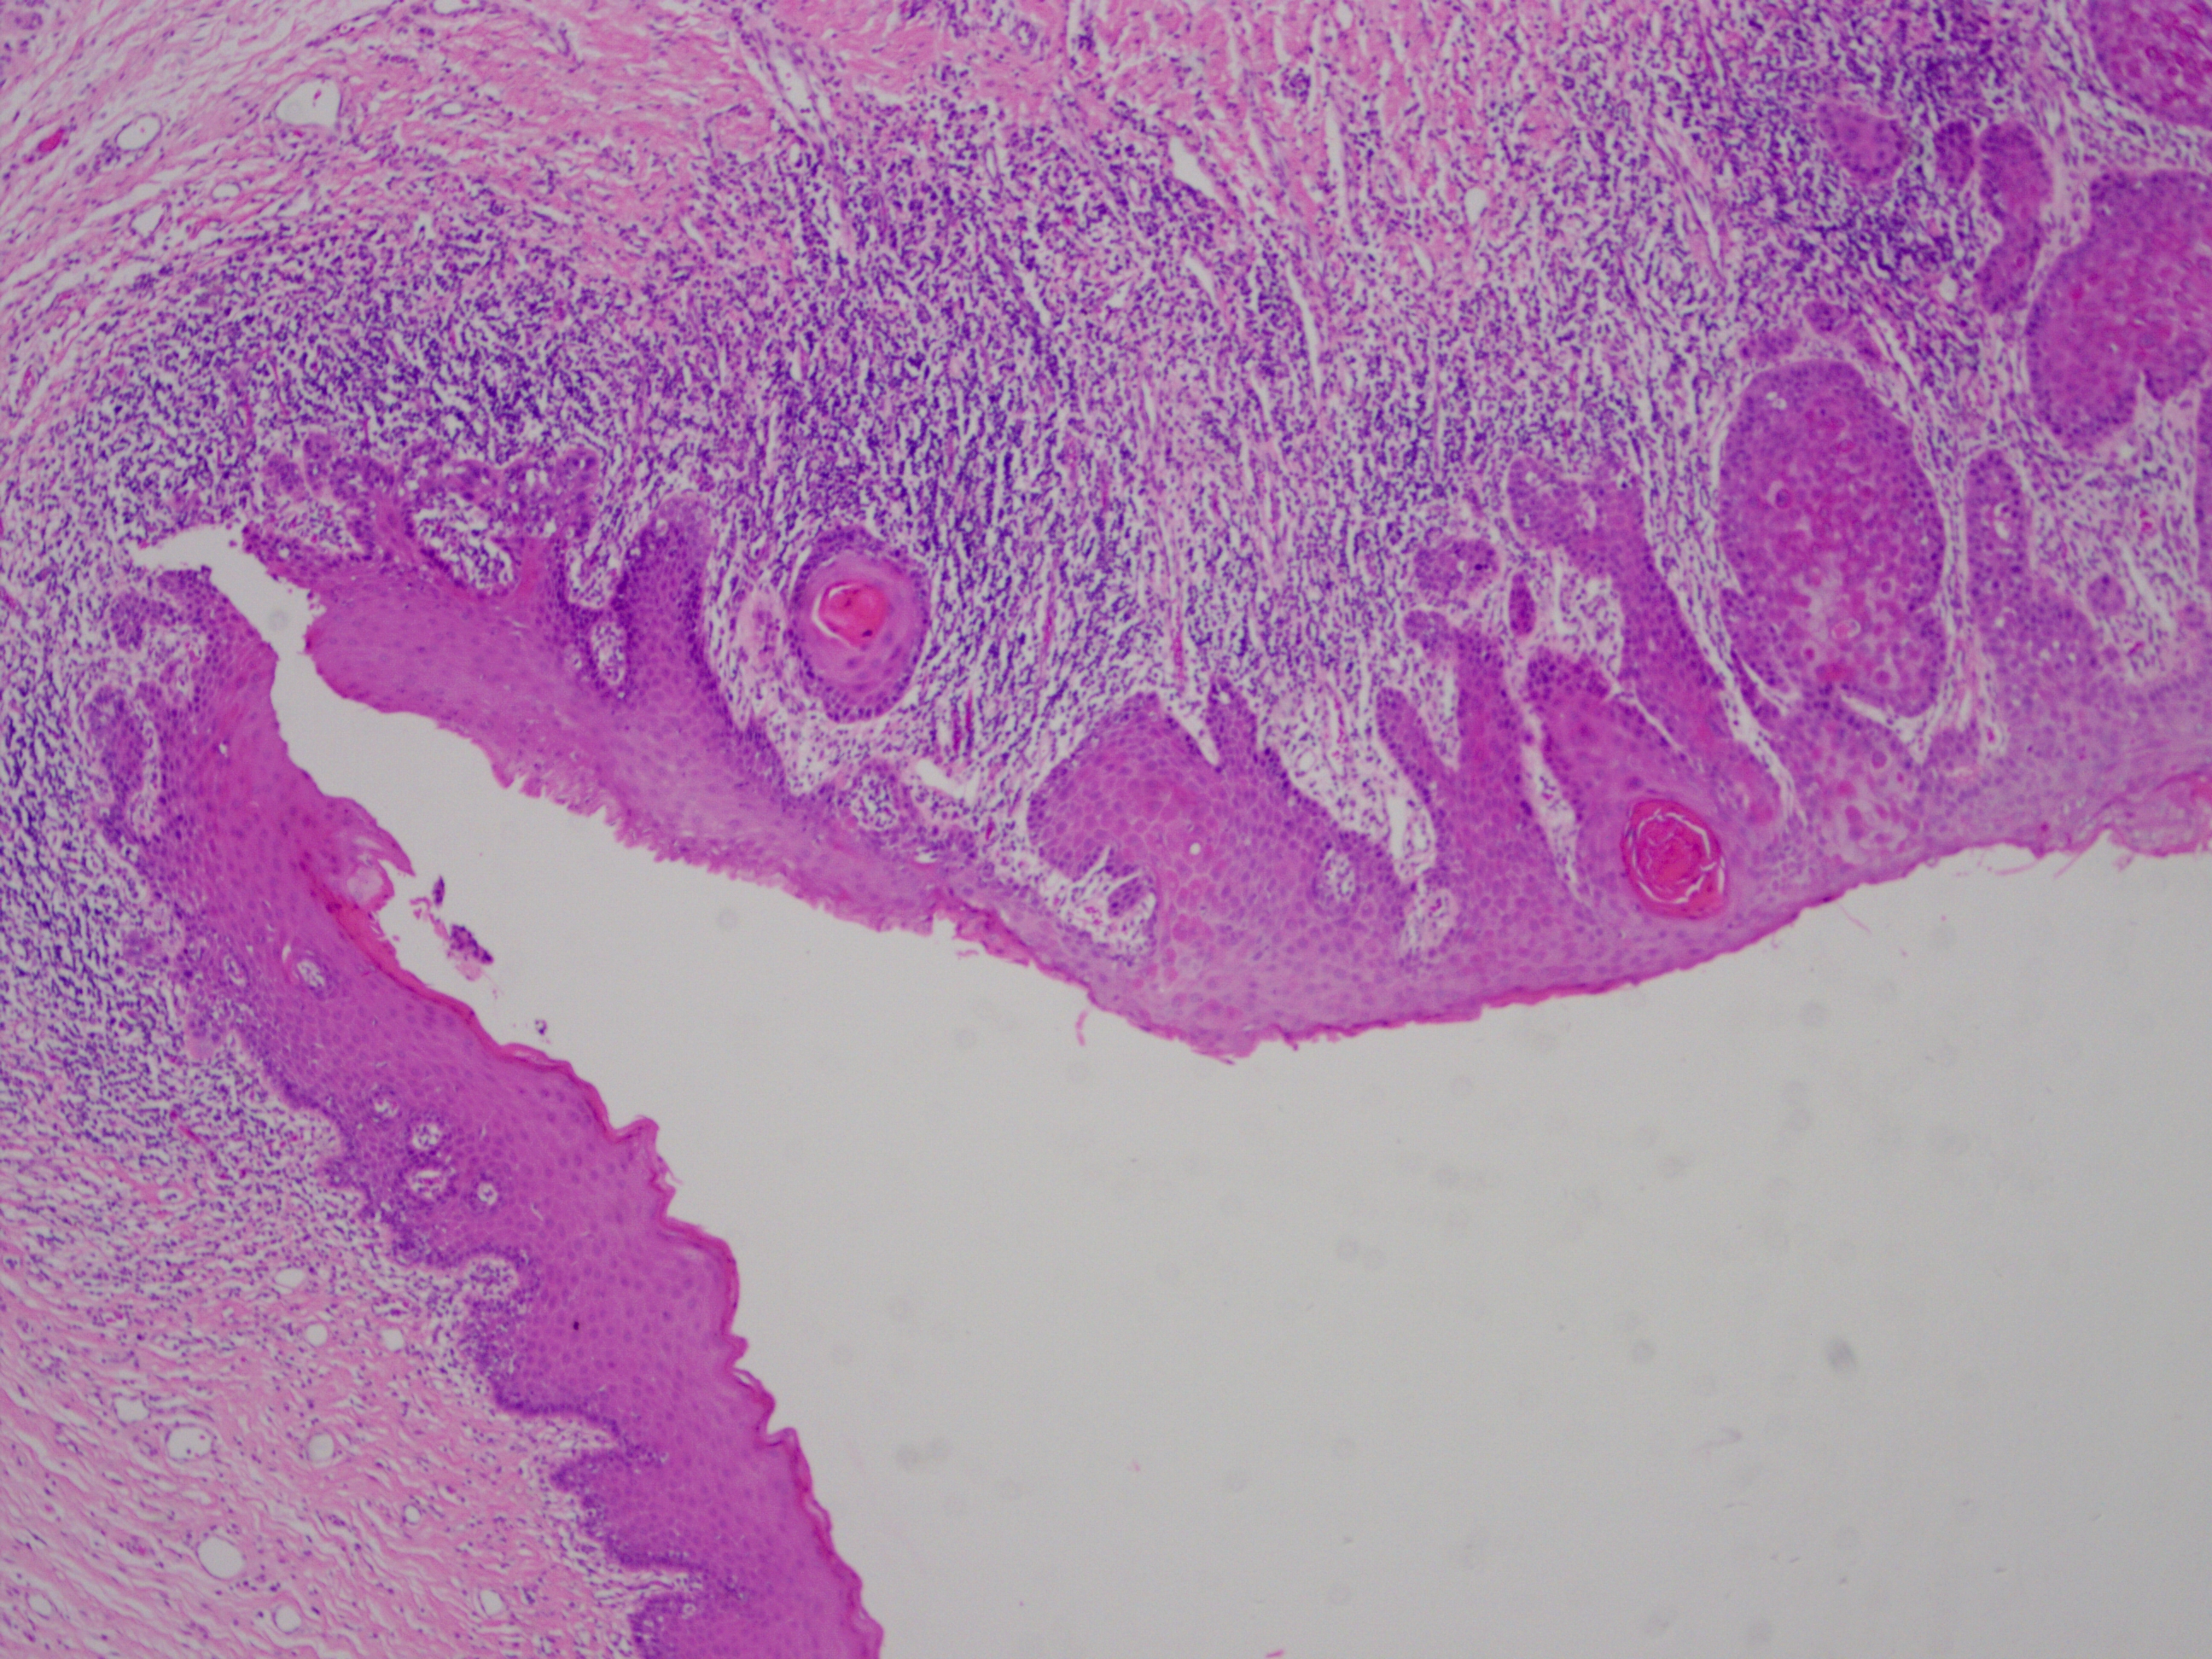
Above: 4x objective.
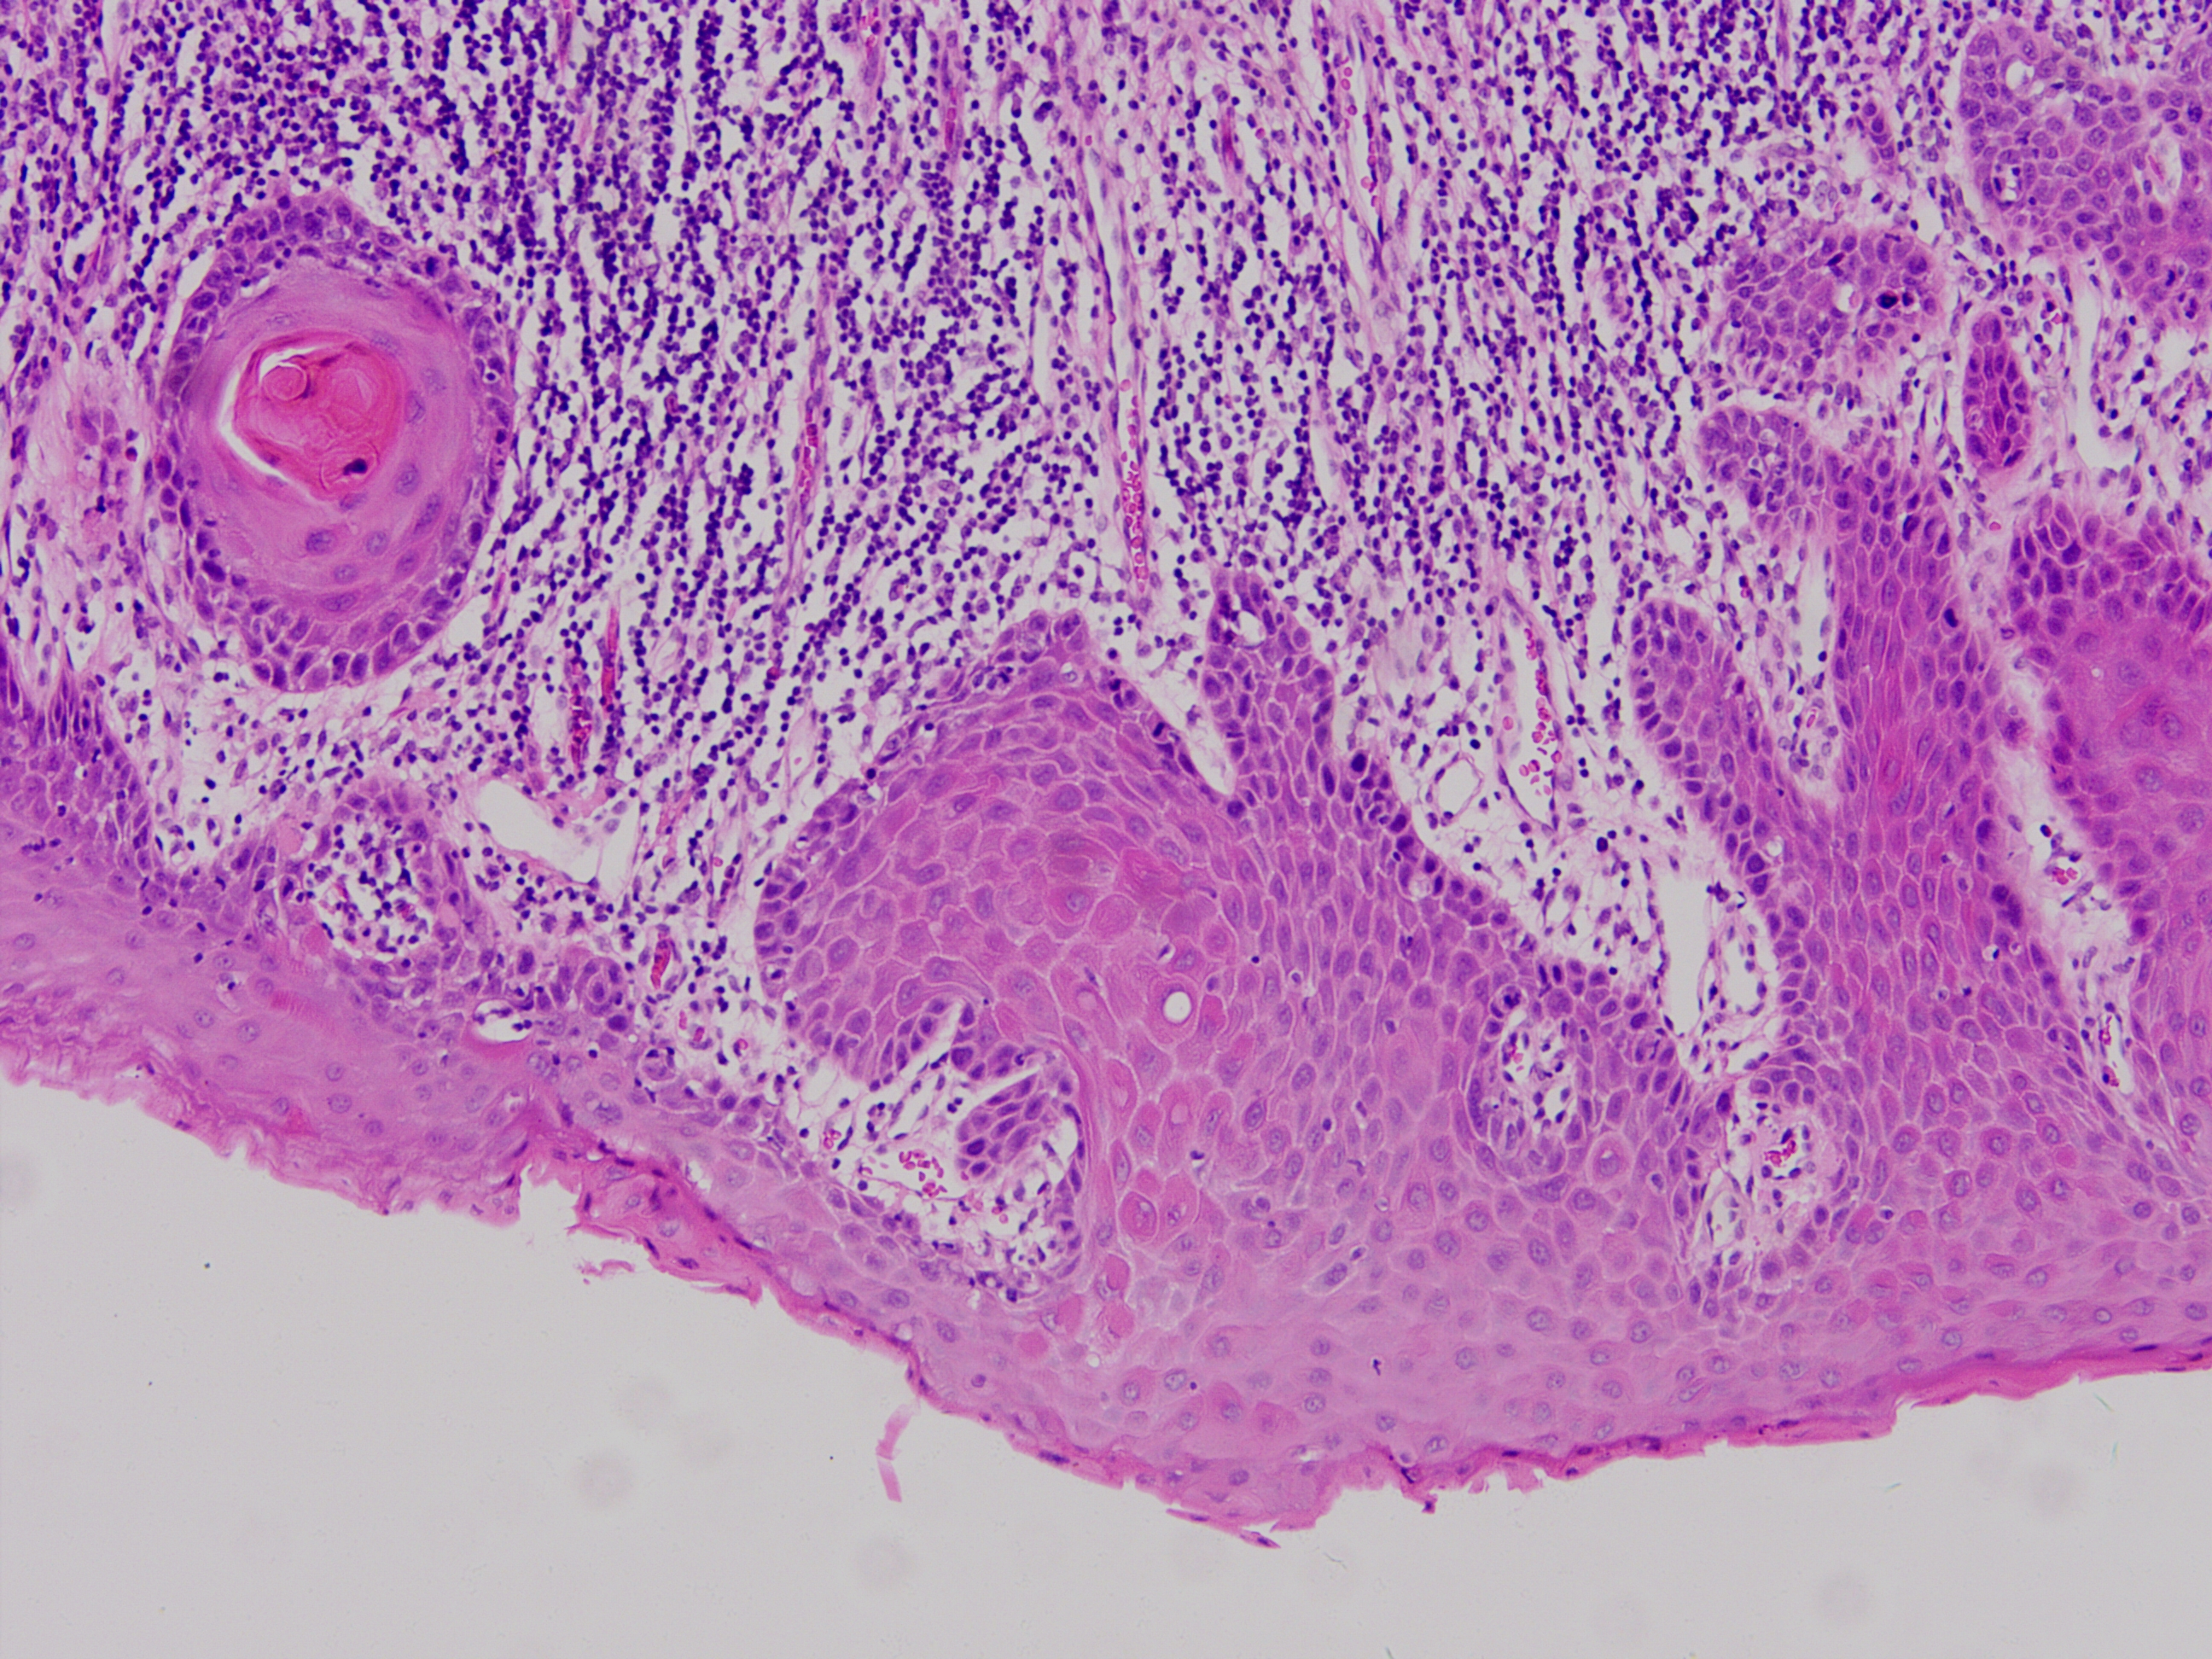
Above: 10x objective.
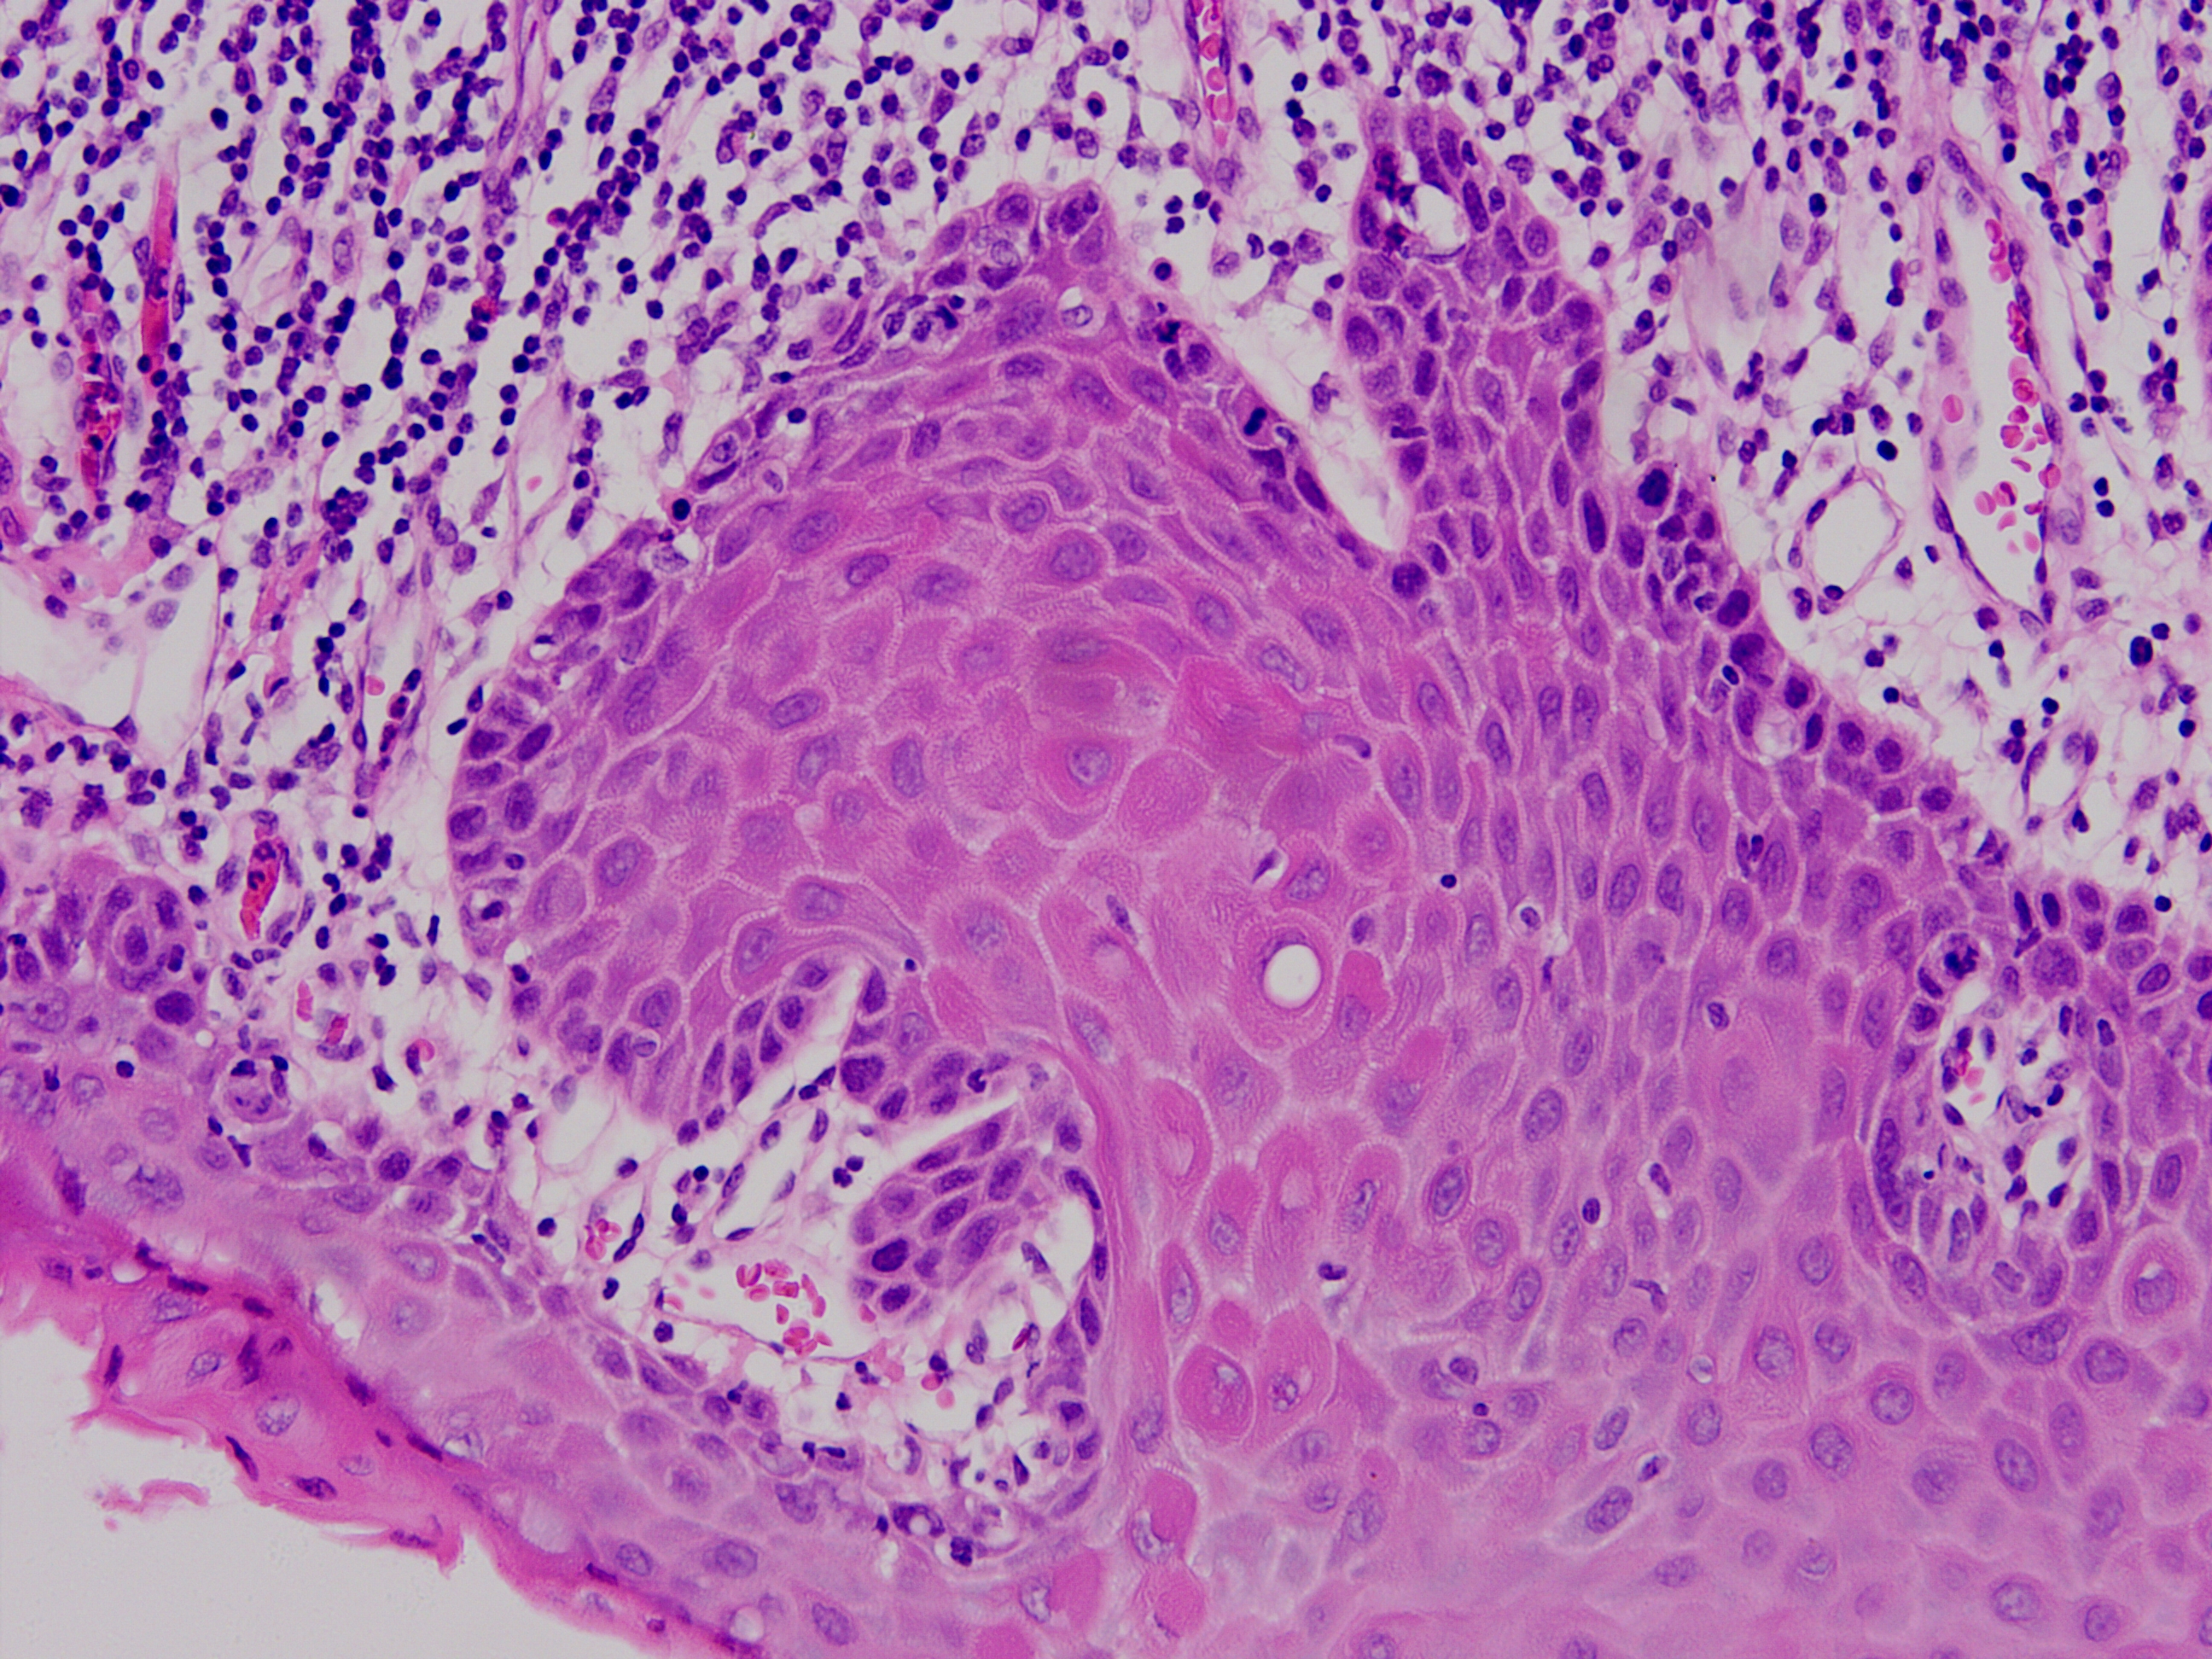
Above: 20x objective.
Hematoxylin and eosin section from the tongue, with the tumor photographed through the microscope.
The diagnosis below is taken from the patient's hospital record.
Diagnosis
Oral squamous cell carcinoma.